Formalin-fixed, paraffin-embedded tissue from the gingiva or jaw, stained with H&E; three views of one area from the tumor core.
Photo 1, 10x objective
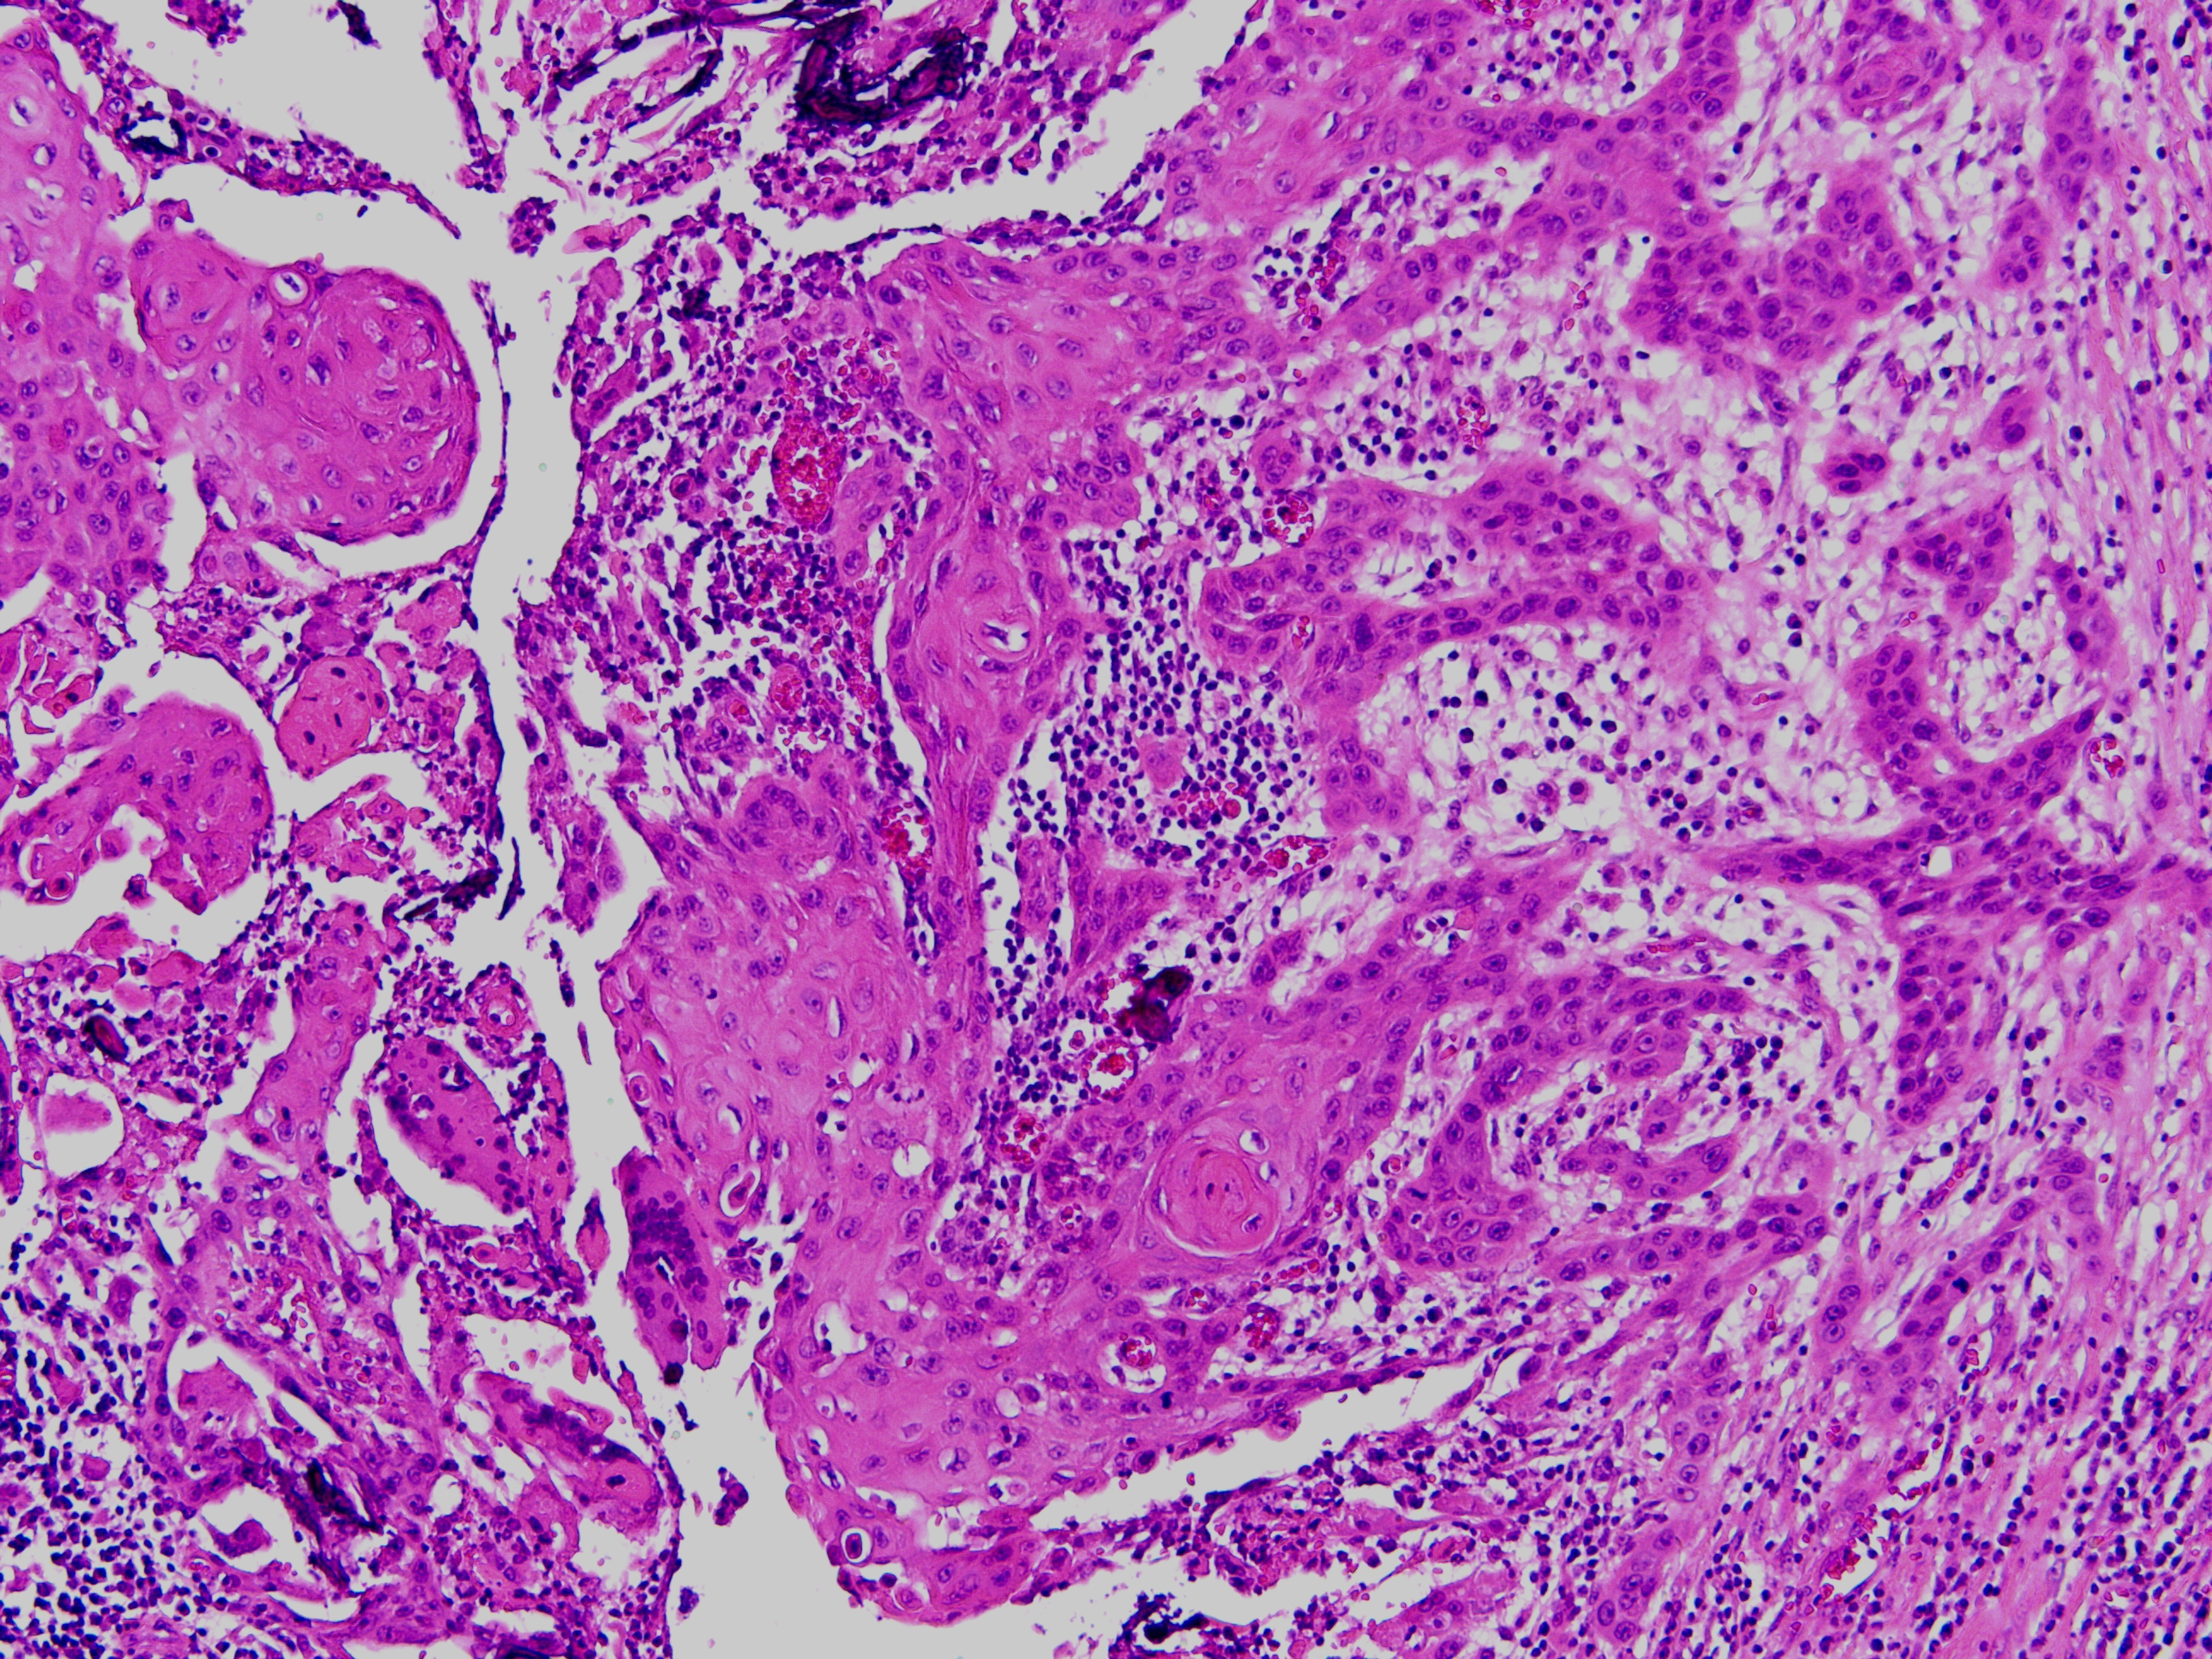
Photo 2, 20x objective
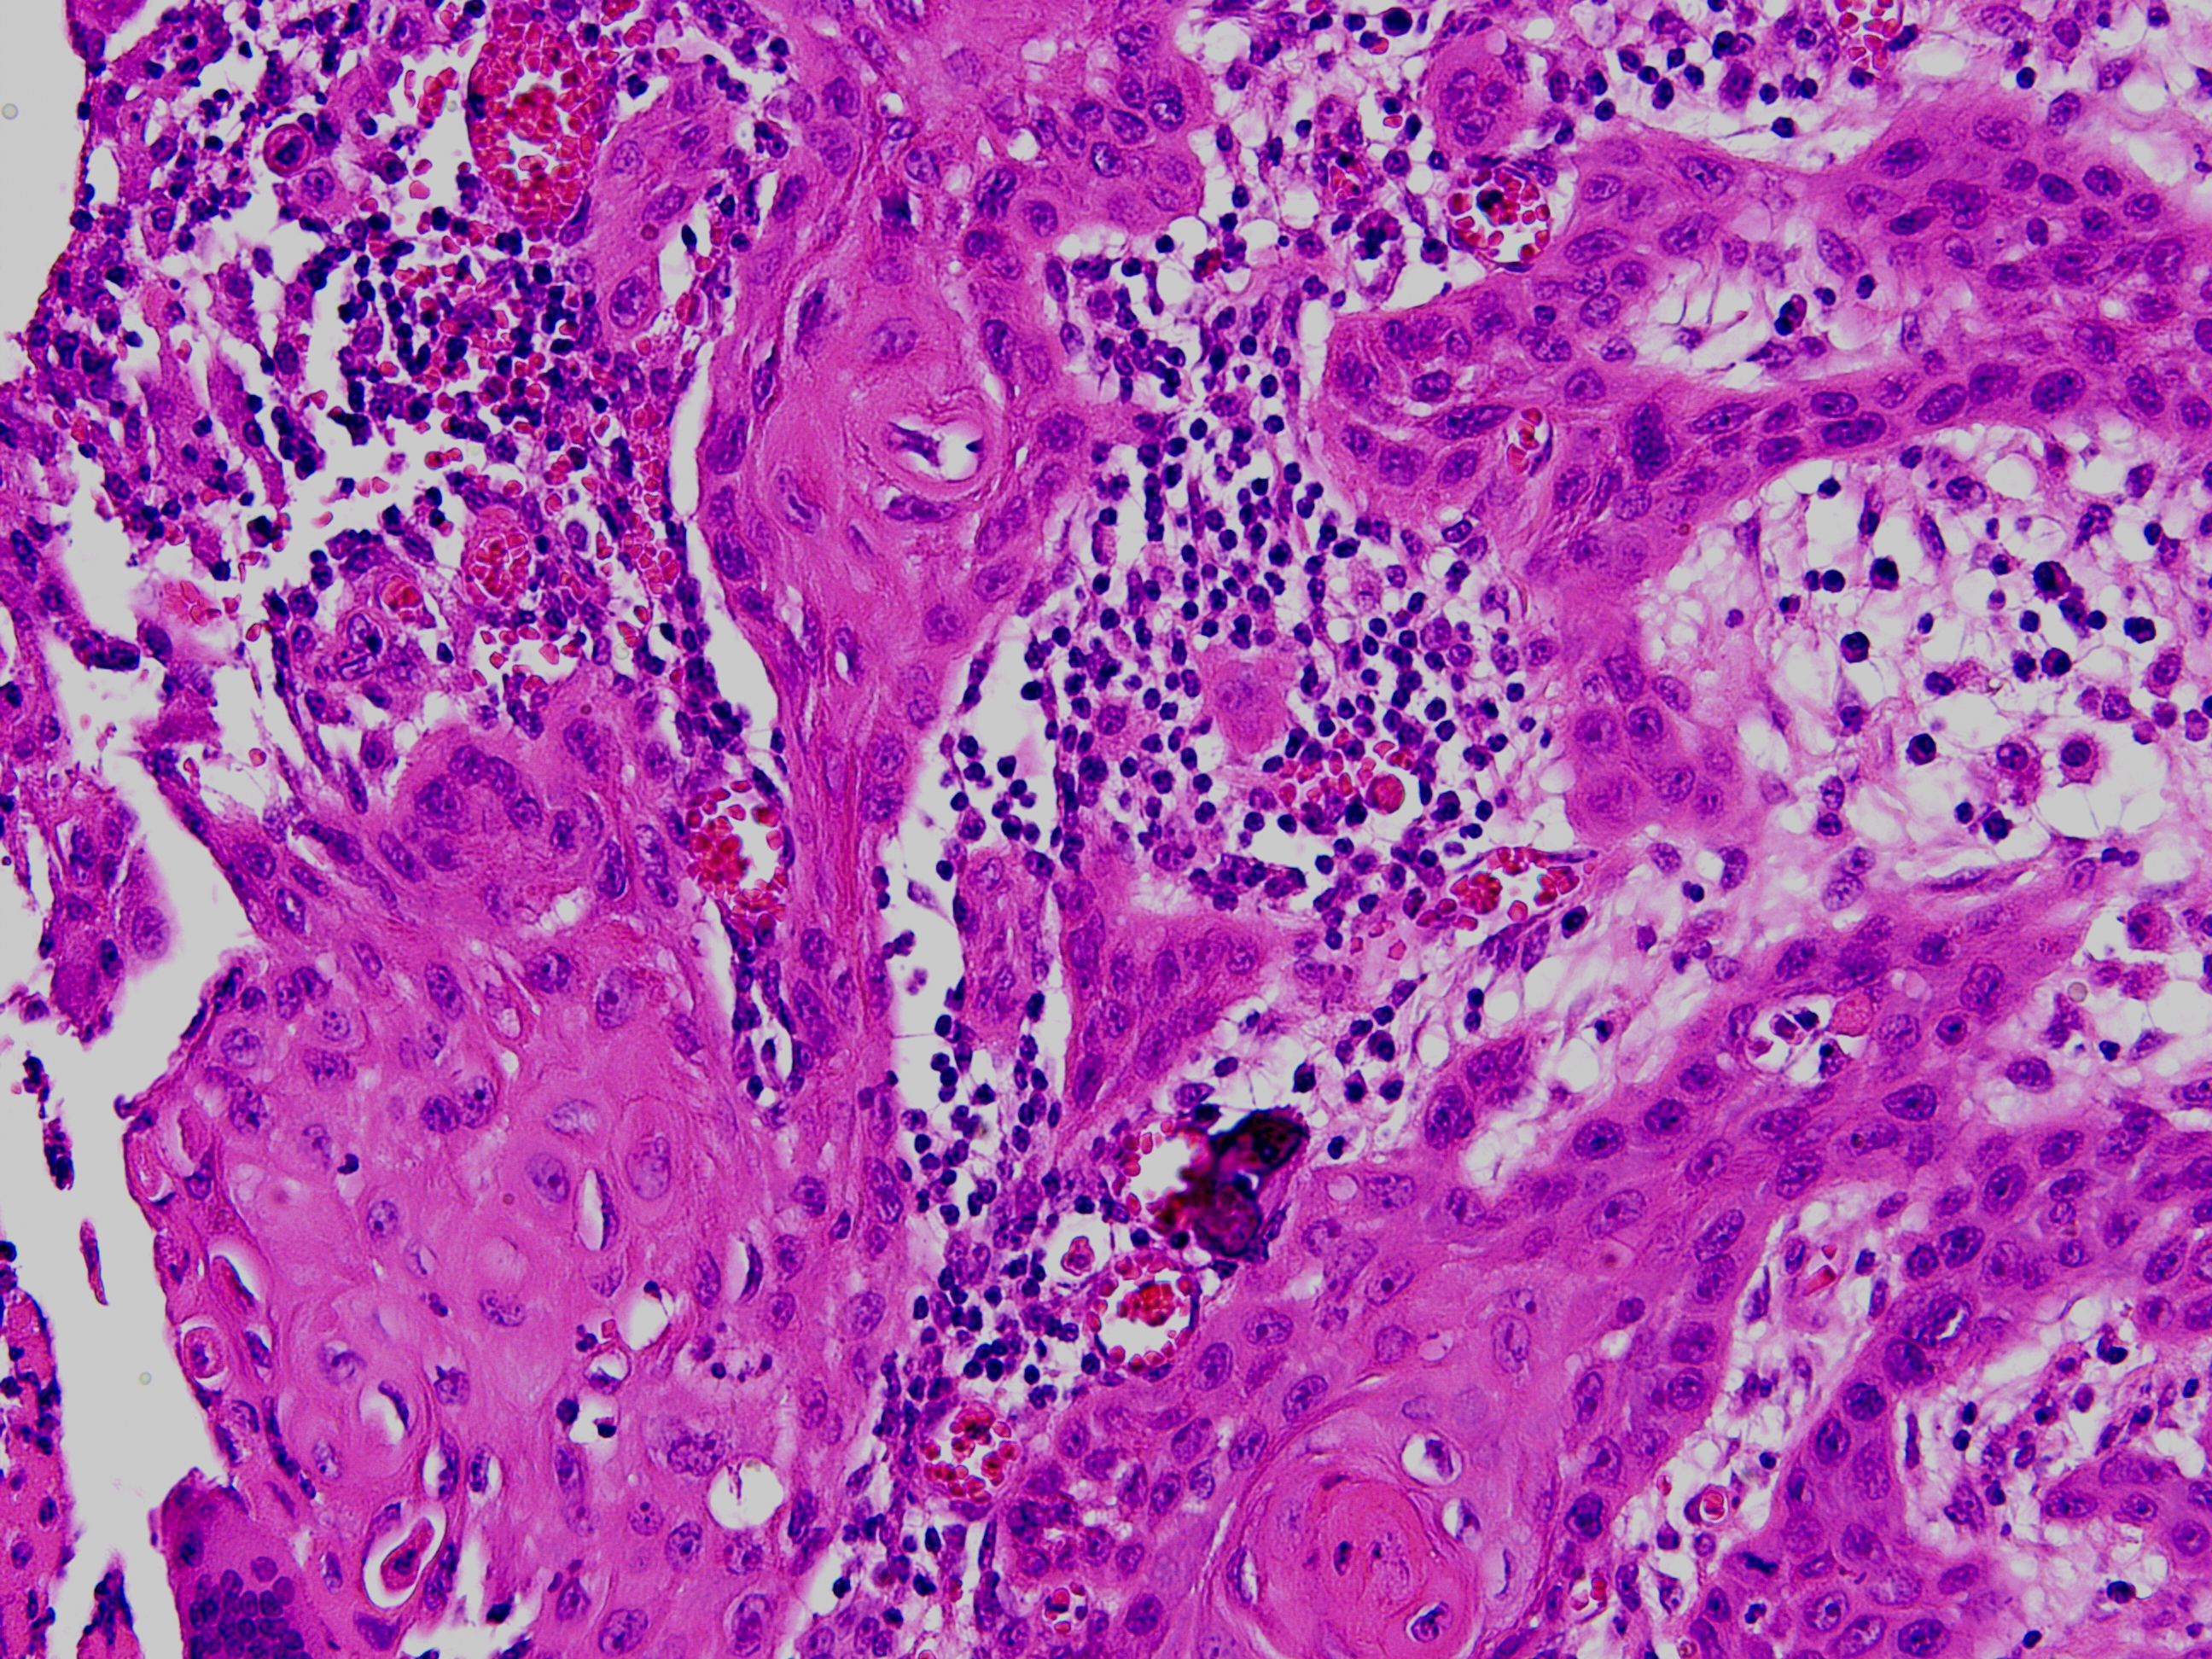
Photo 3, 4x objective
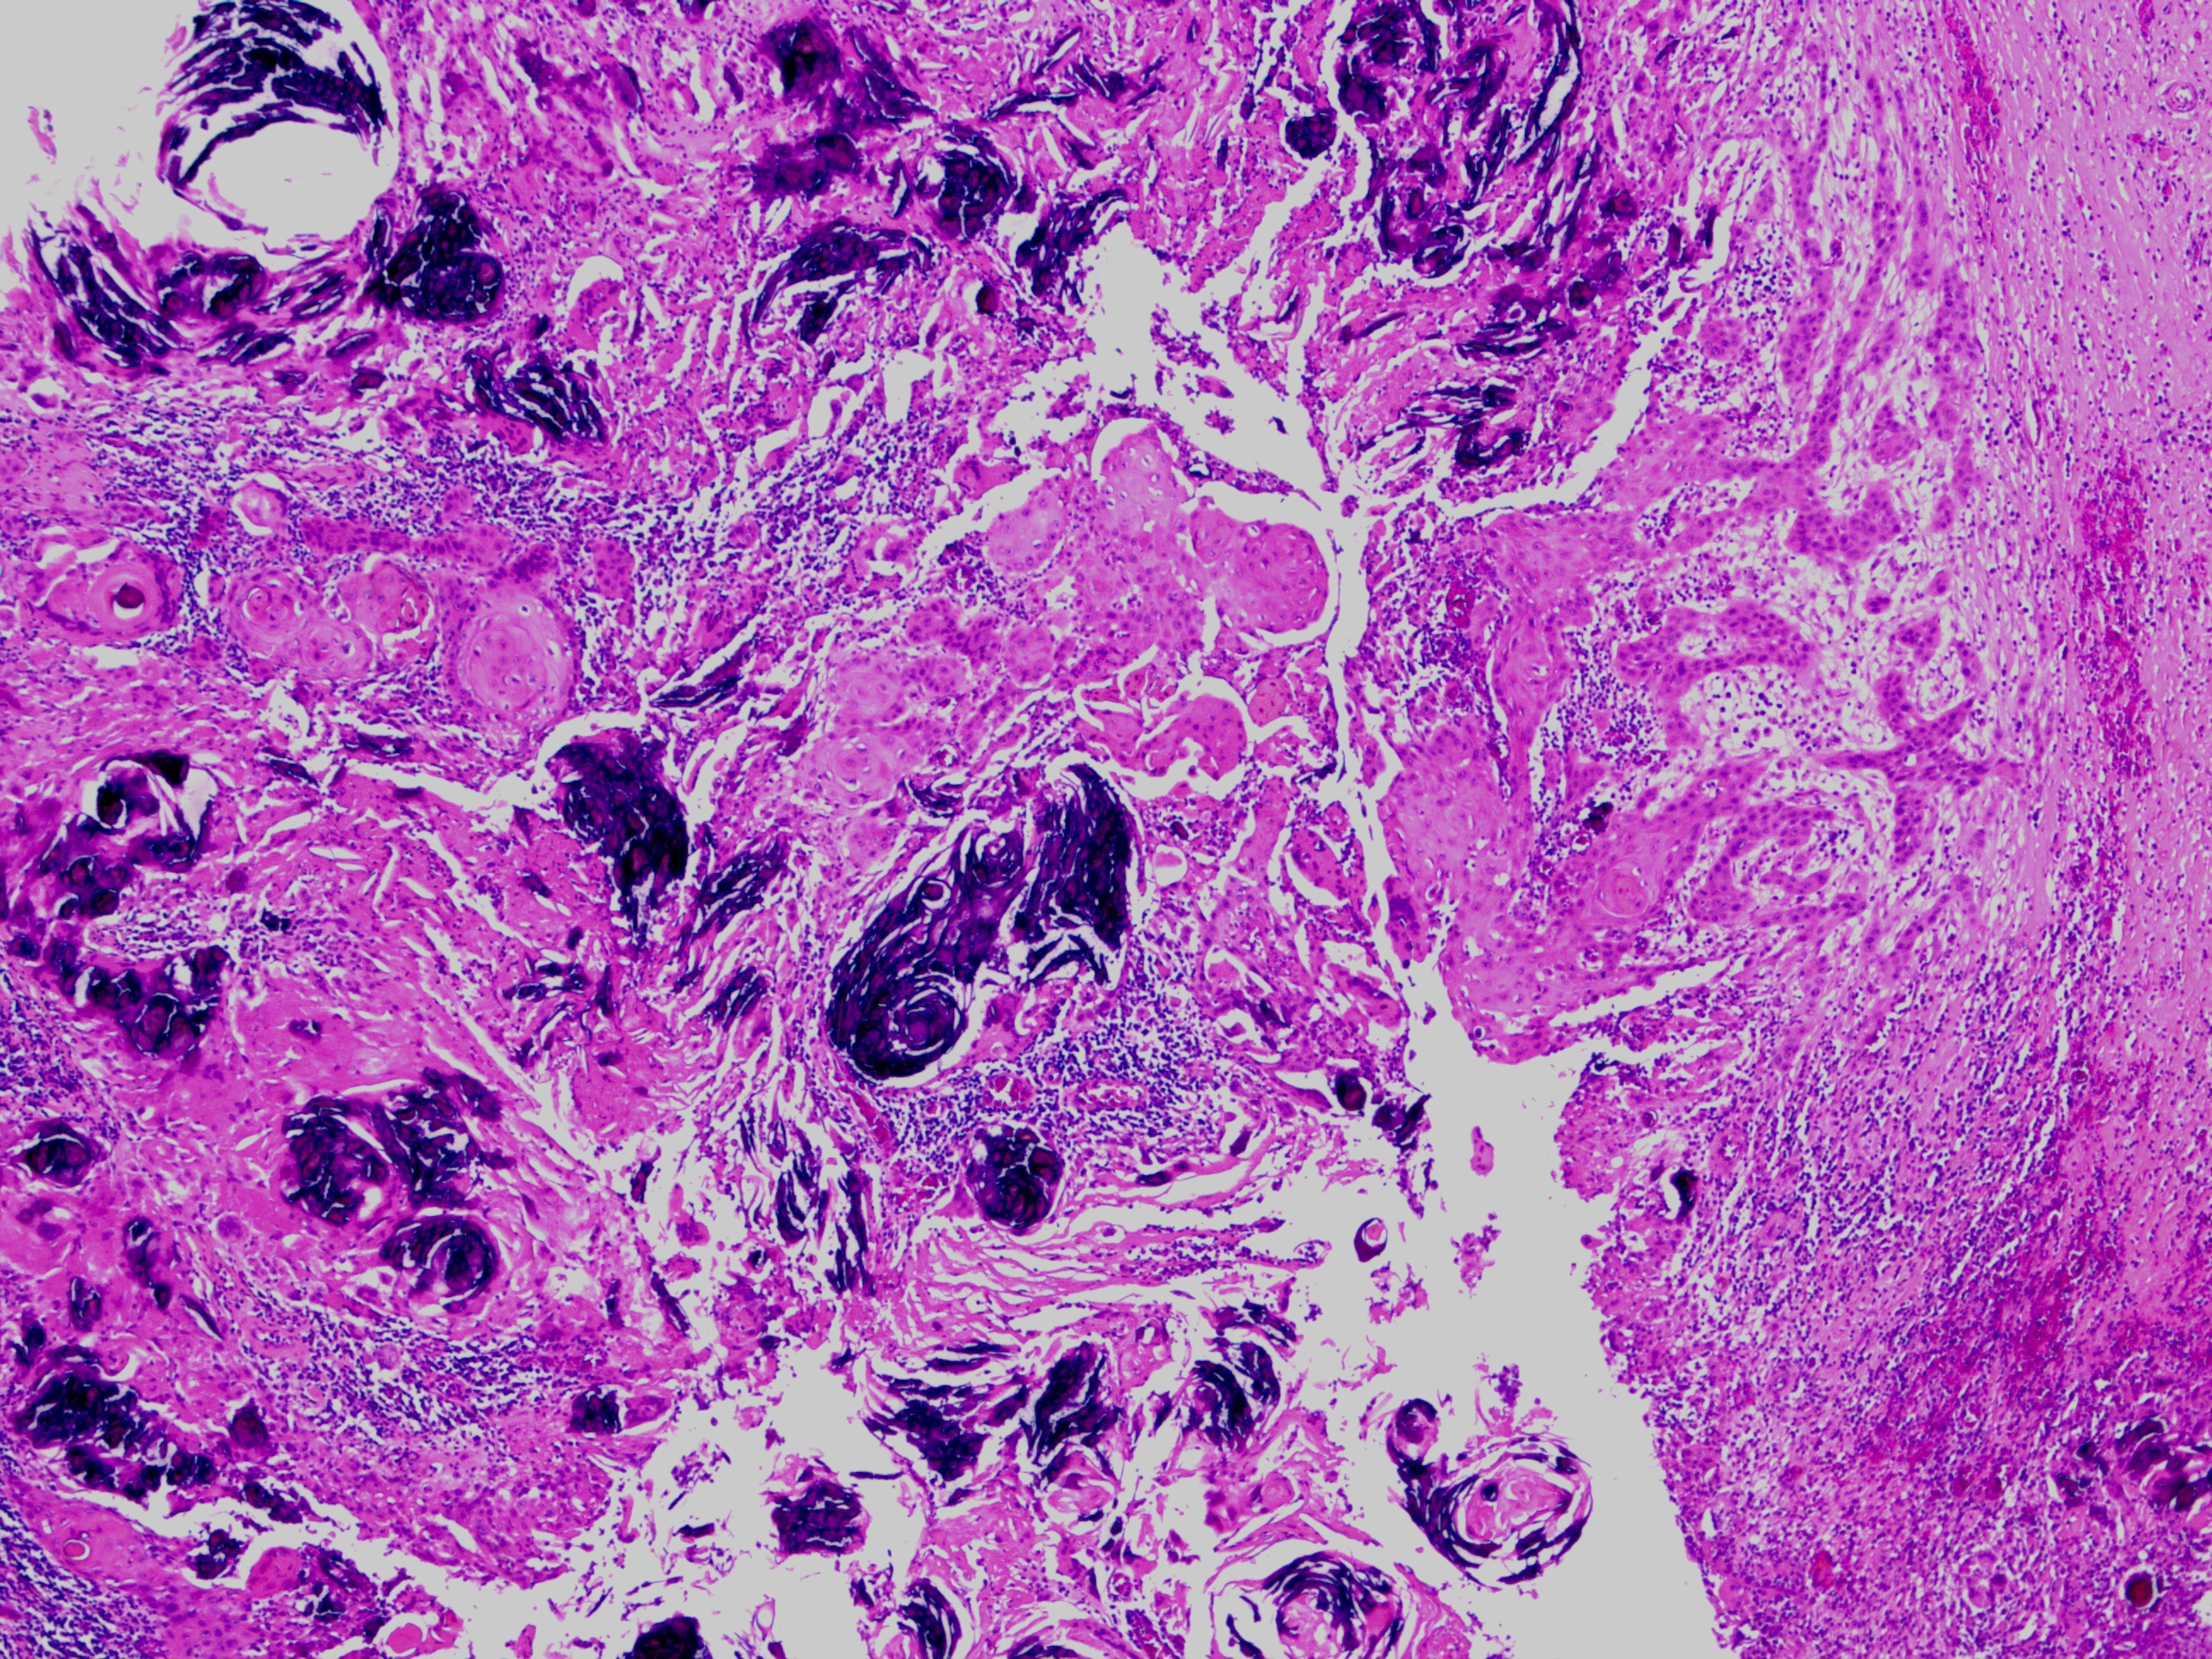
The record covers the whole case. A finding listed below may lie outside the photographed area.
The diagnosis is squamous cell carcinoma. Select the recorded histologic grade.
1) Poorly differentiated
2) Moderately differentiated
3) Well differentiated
Answer: 3) Well differentiated.
The patient's record lists vascular invasion. The record shows no perineural invasion (PNI) or metastasis to head and neck lymph nodes. The surgical margin was negative.